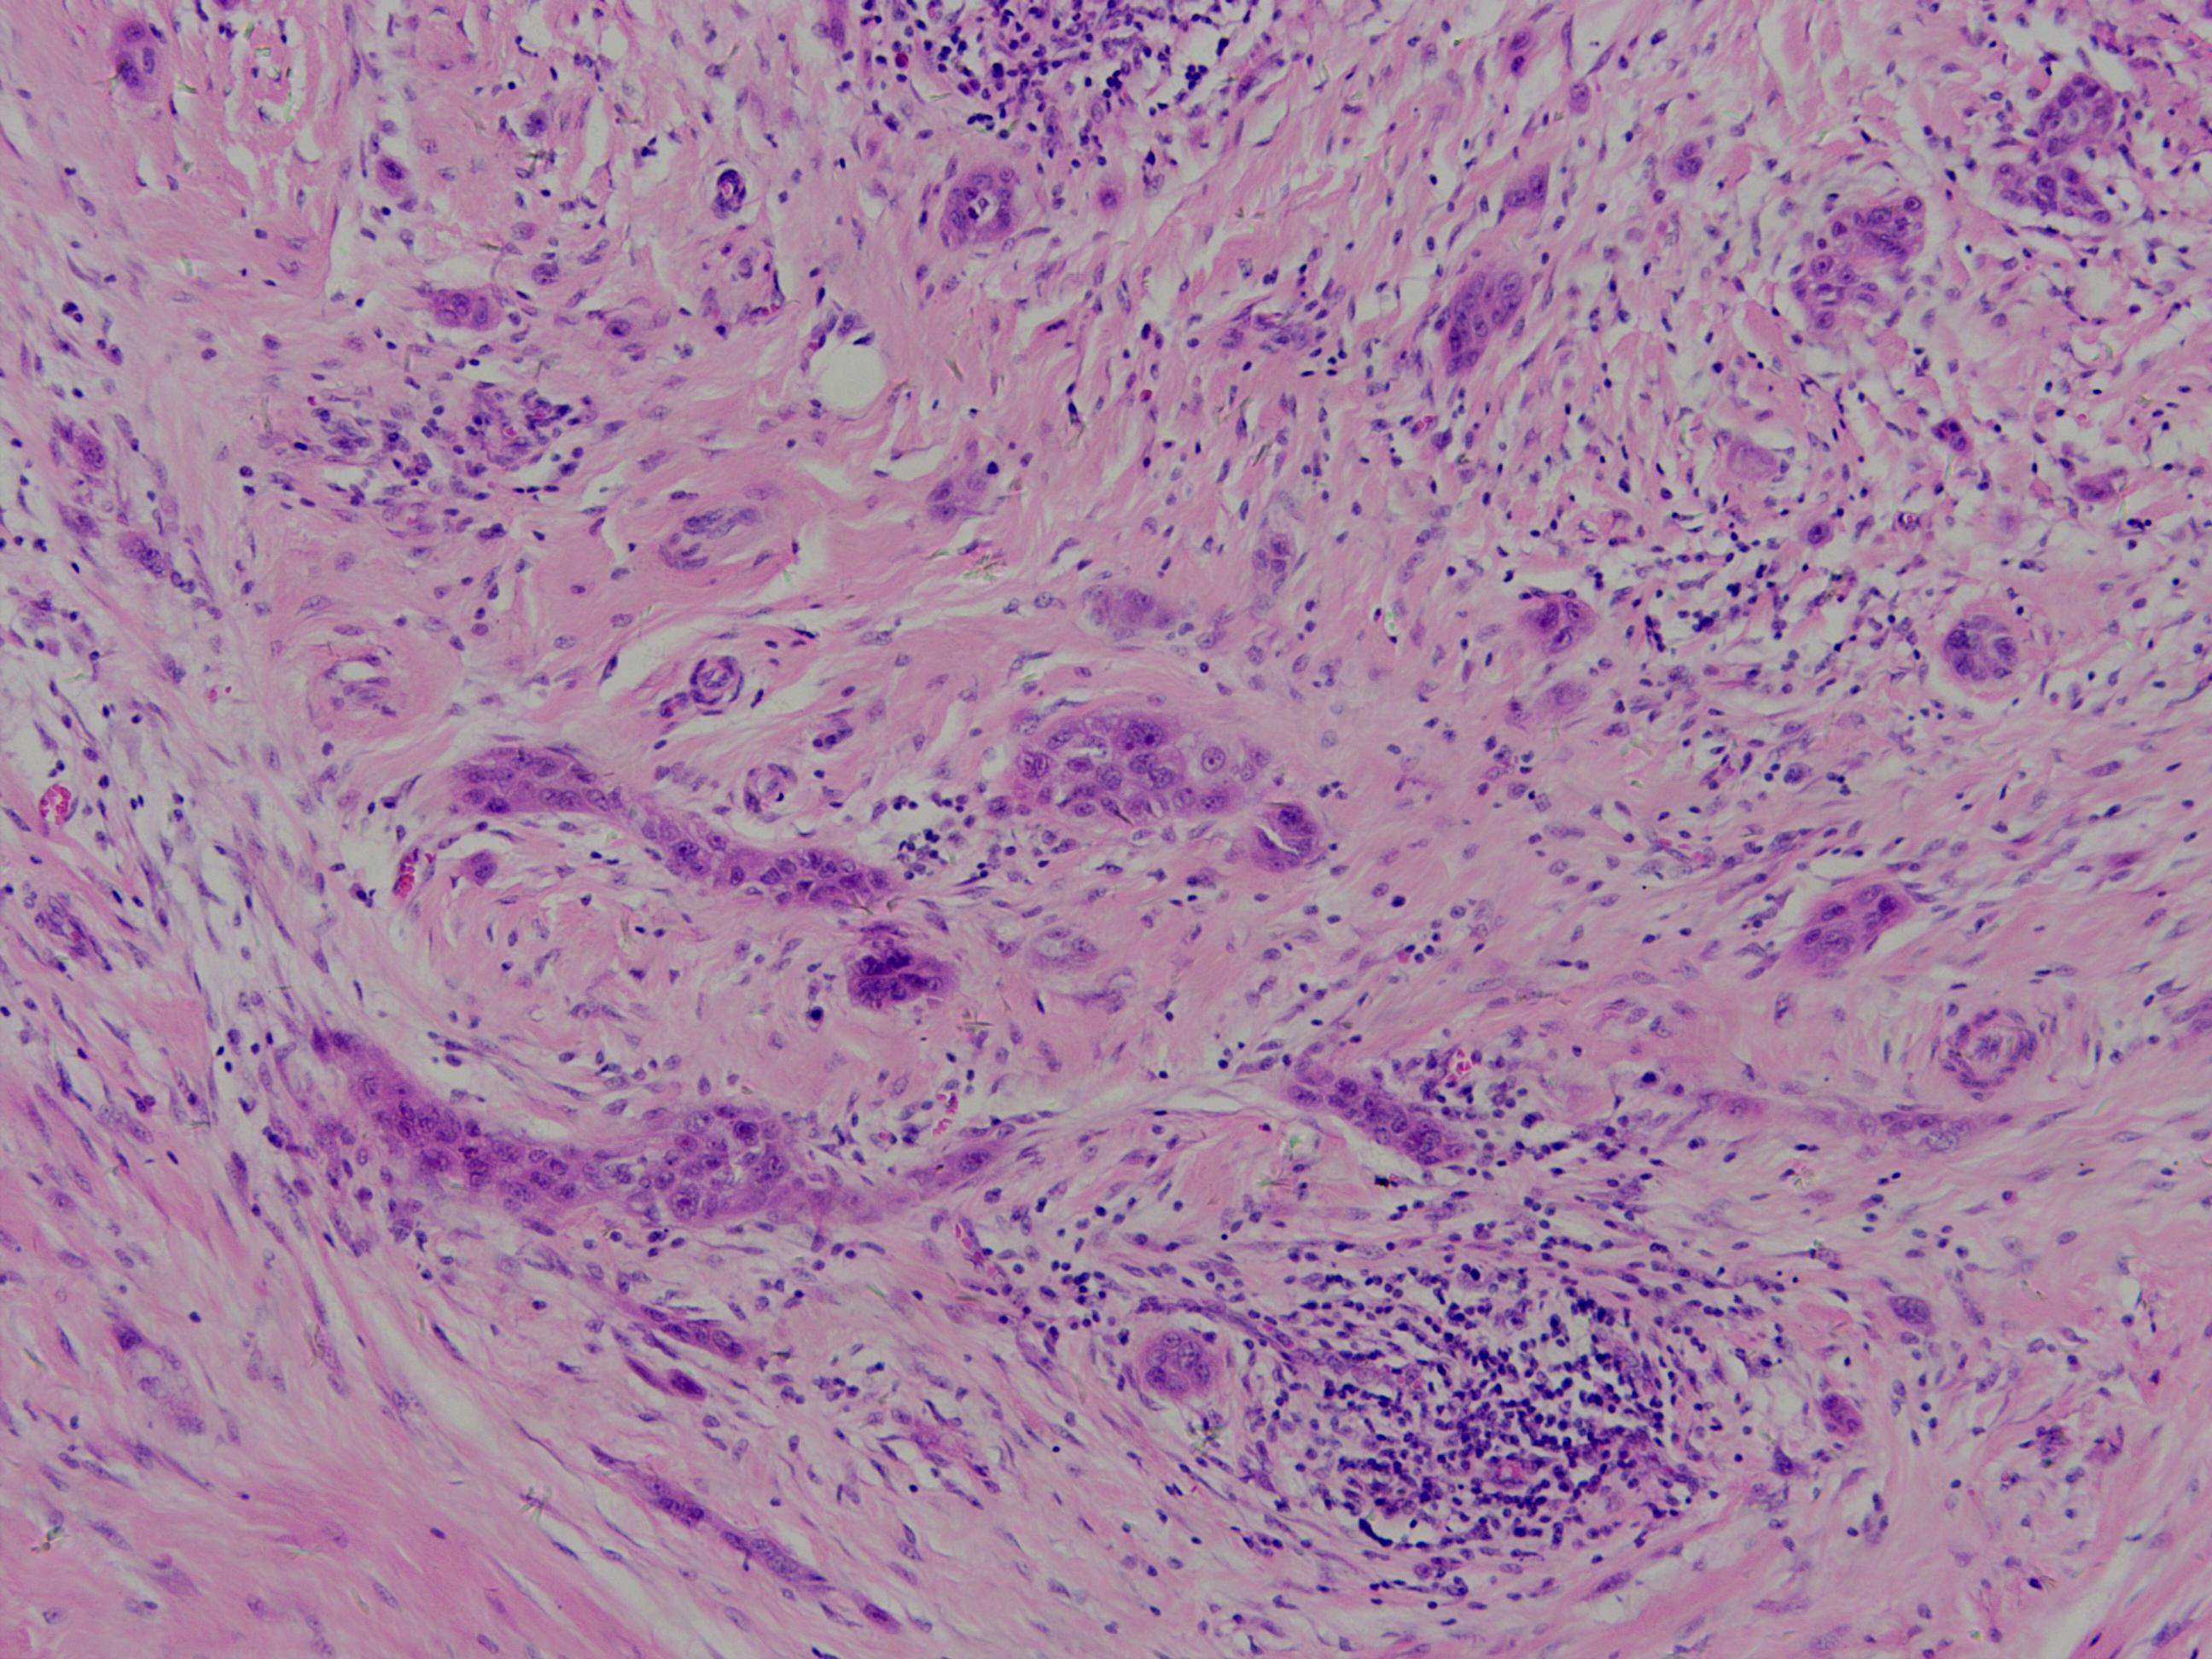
Figure 1. H&E, original magnification ×100.
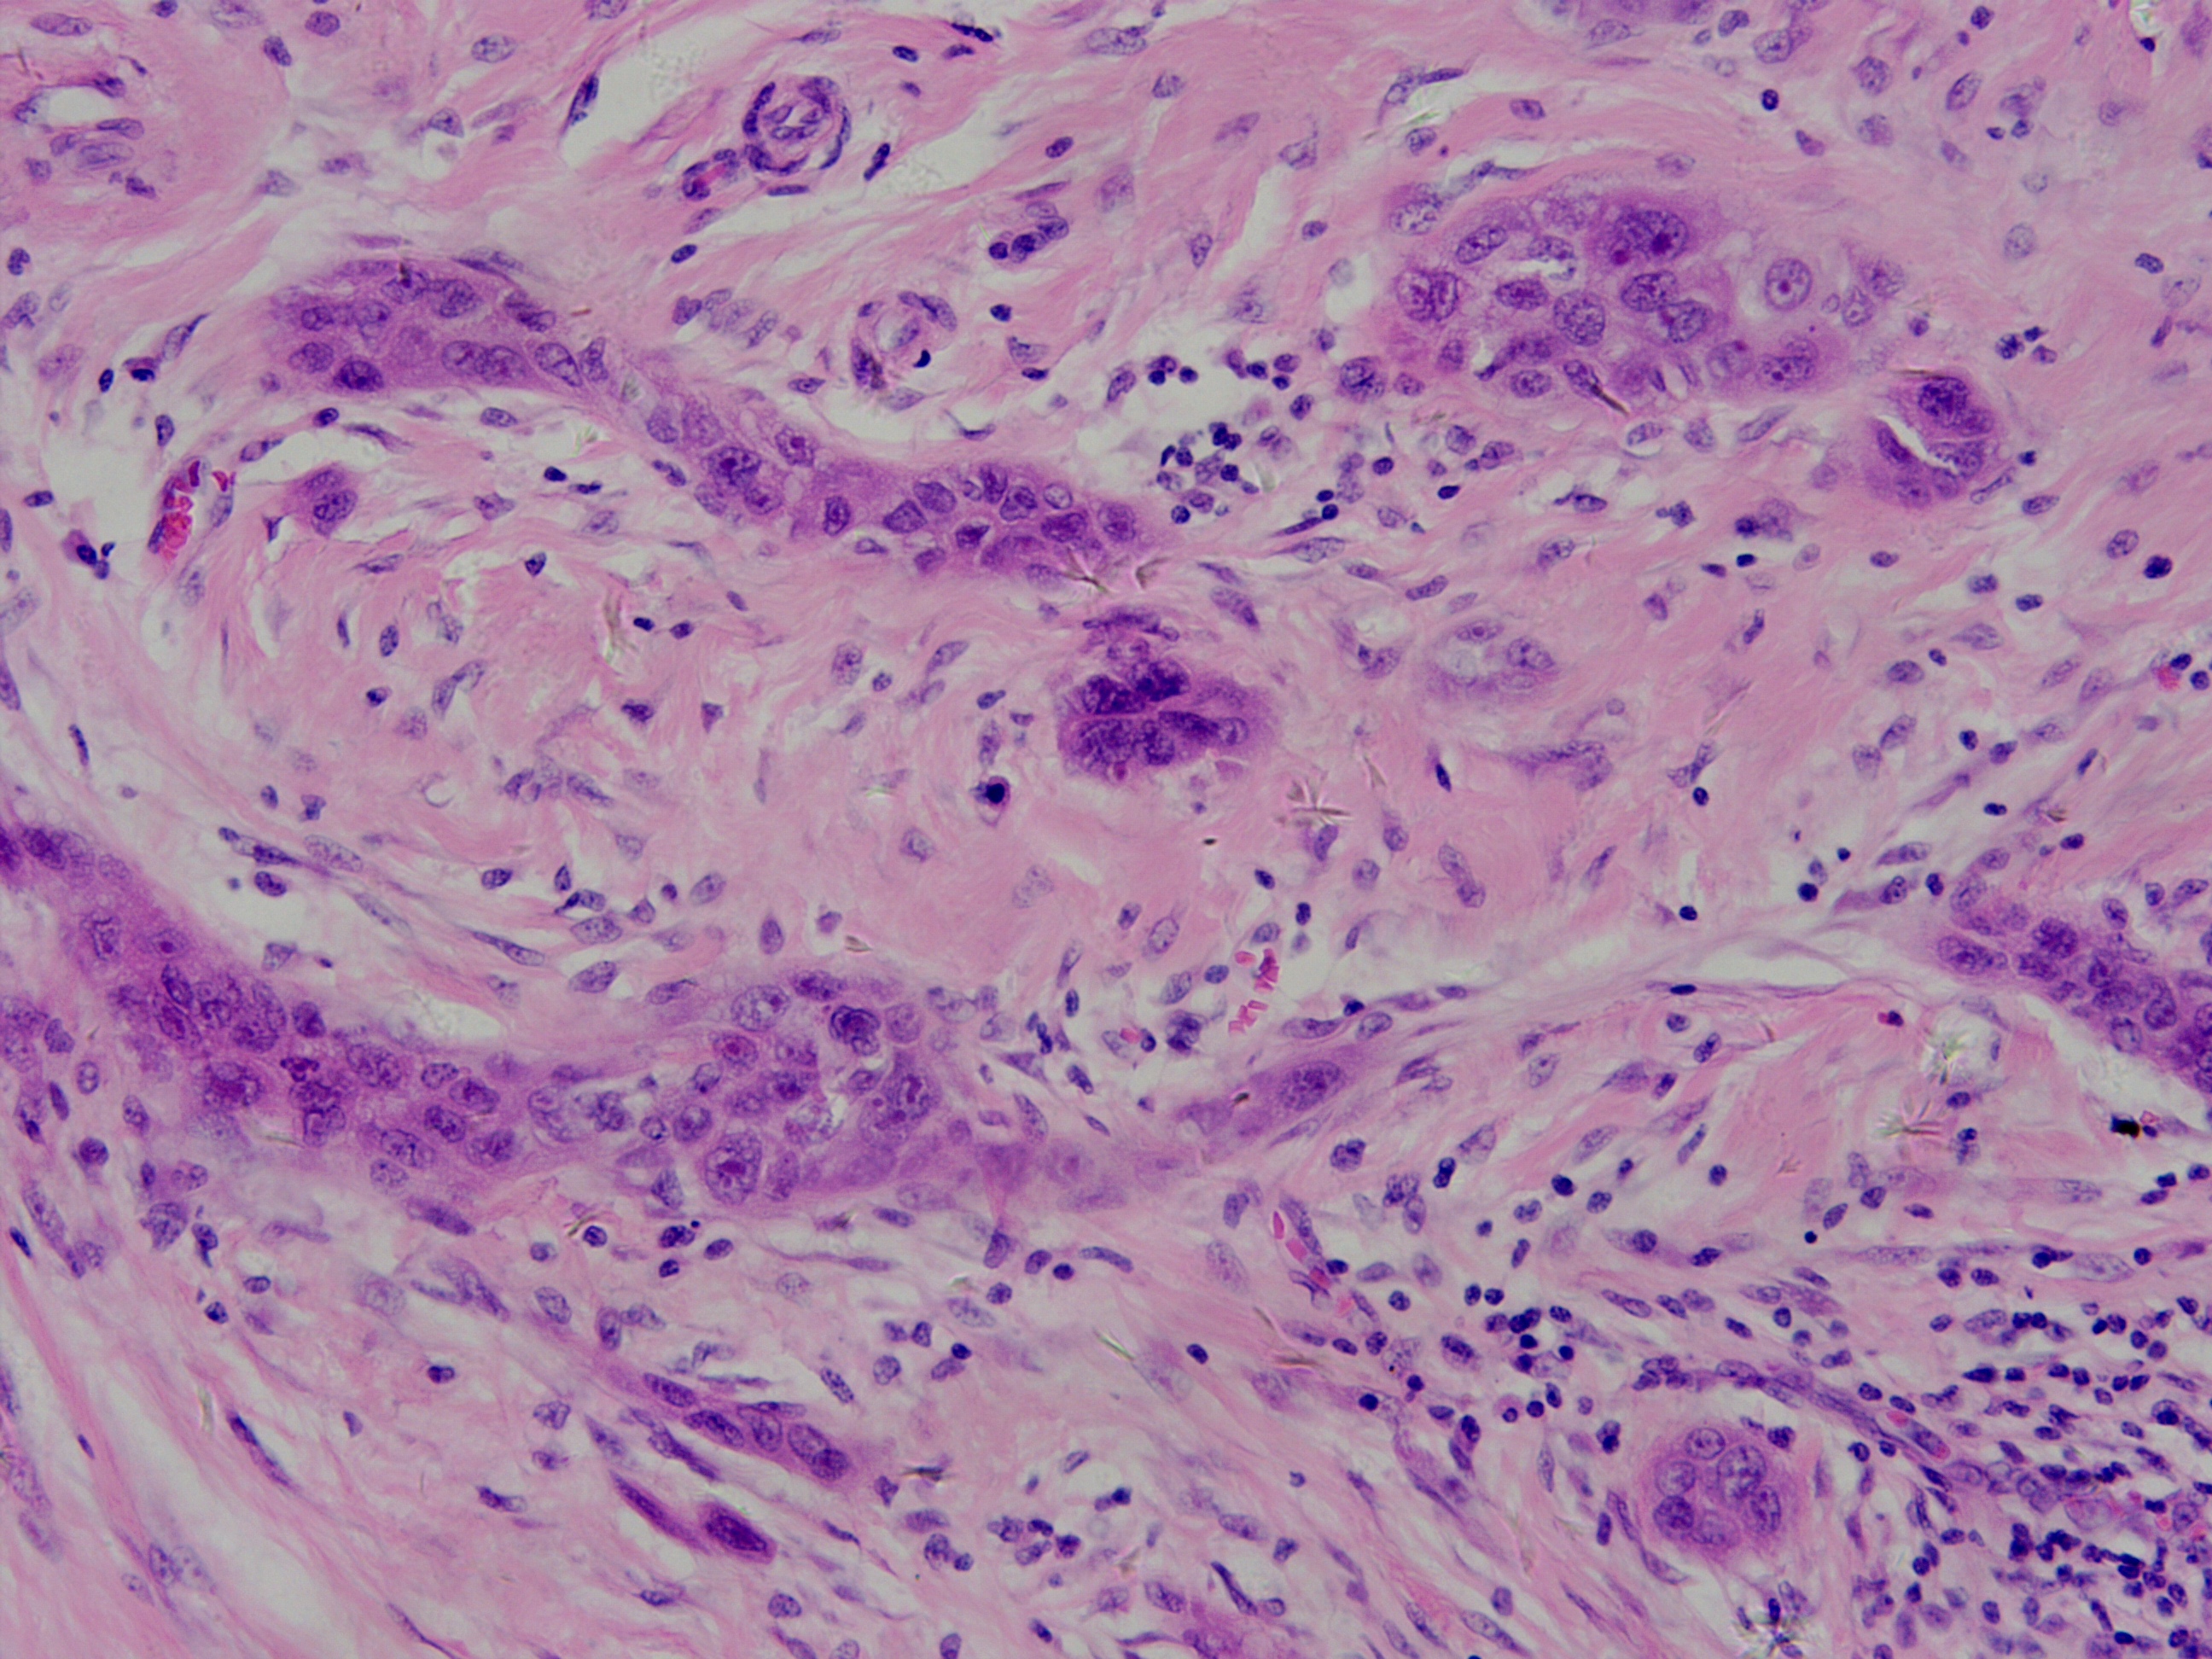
Figure 2. H&E, original magnification ×200.
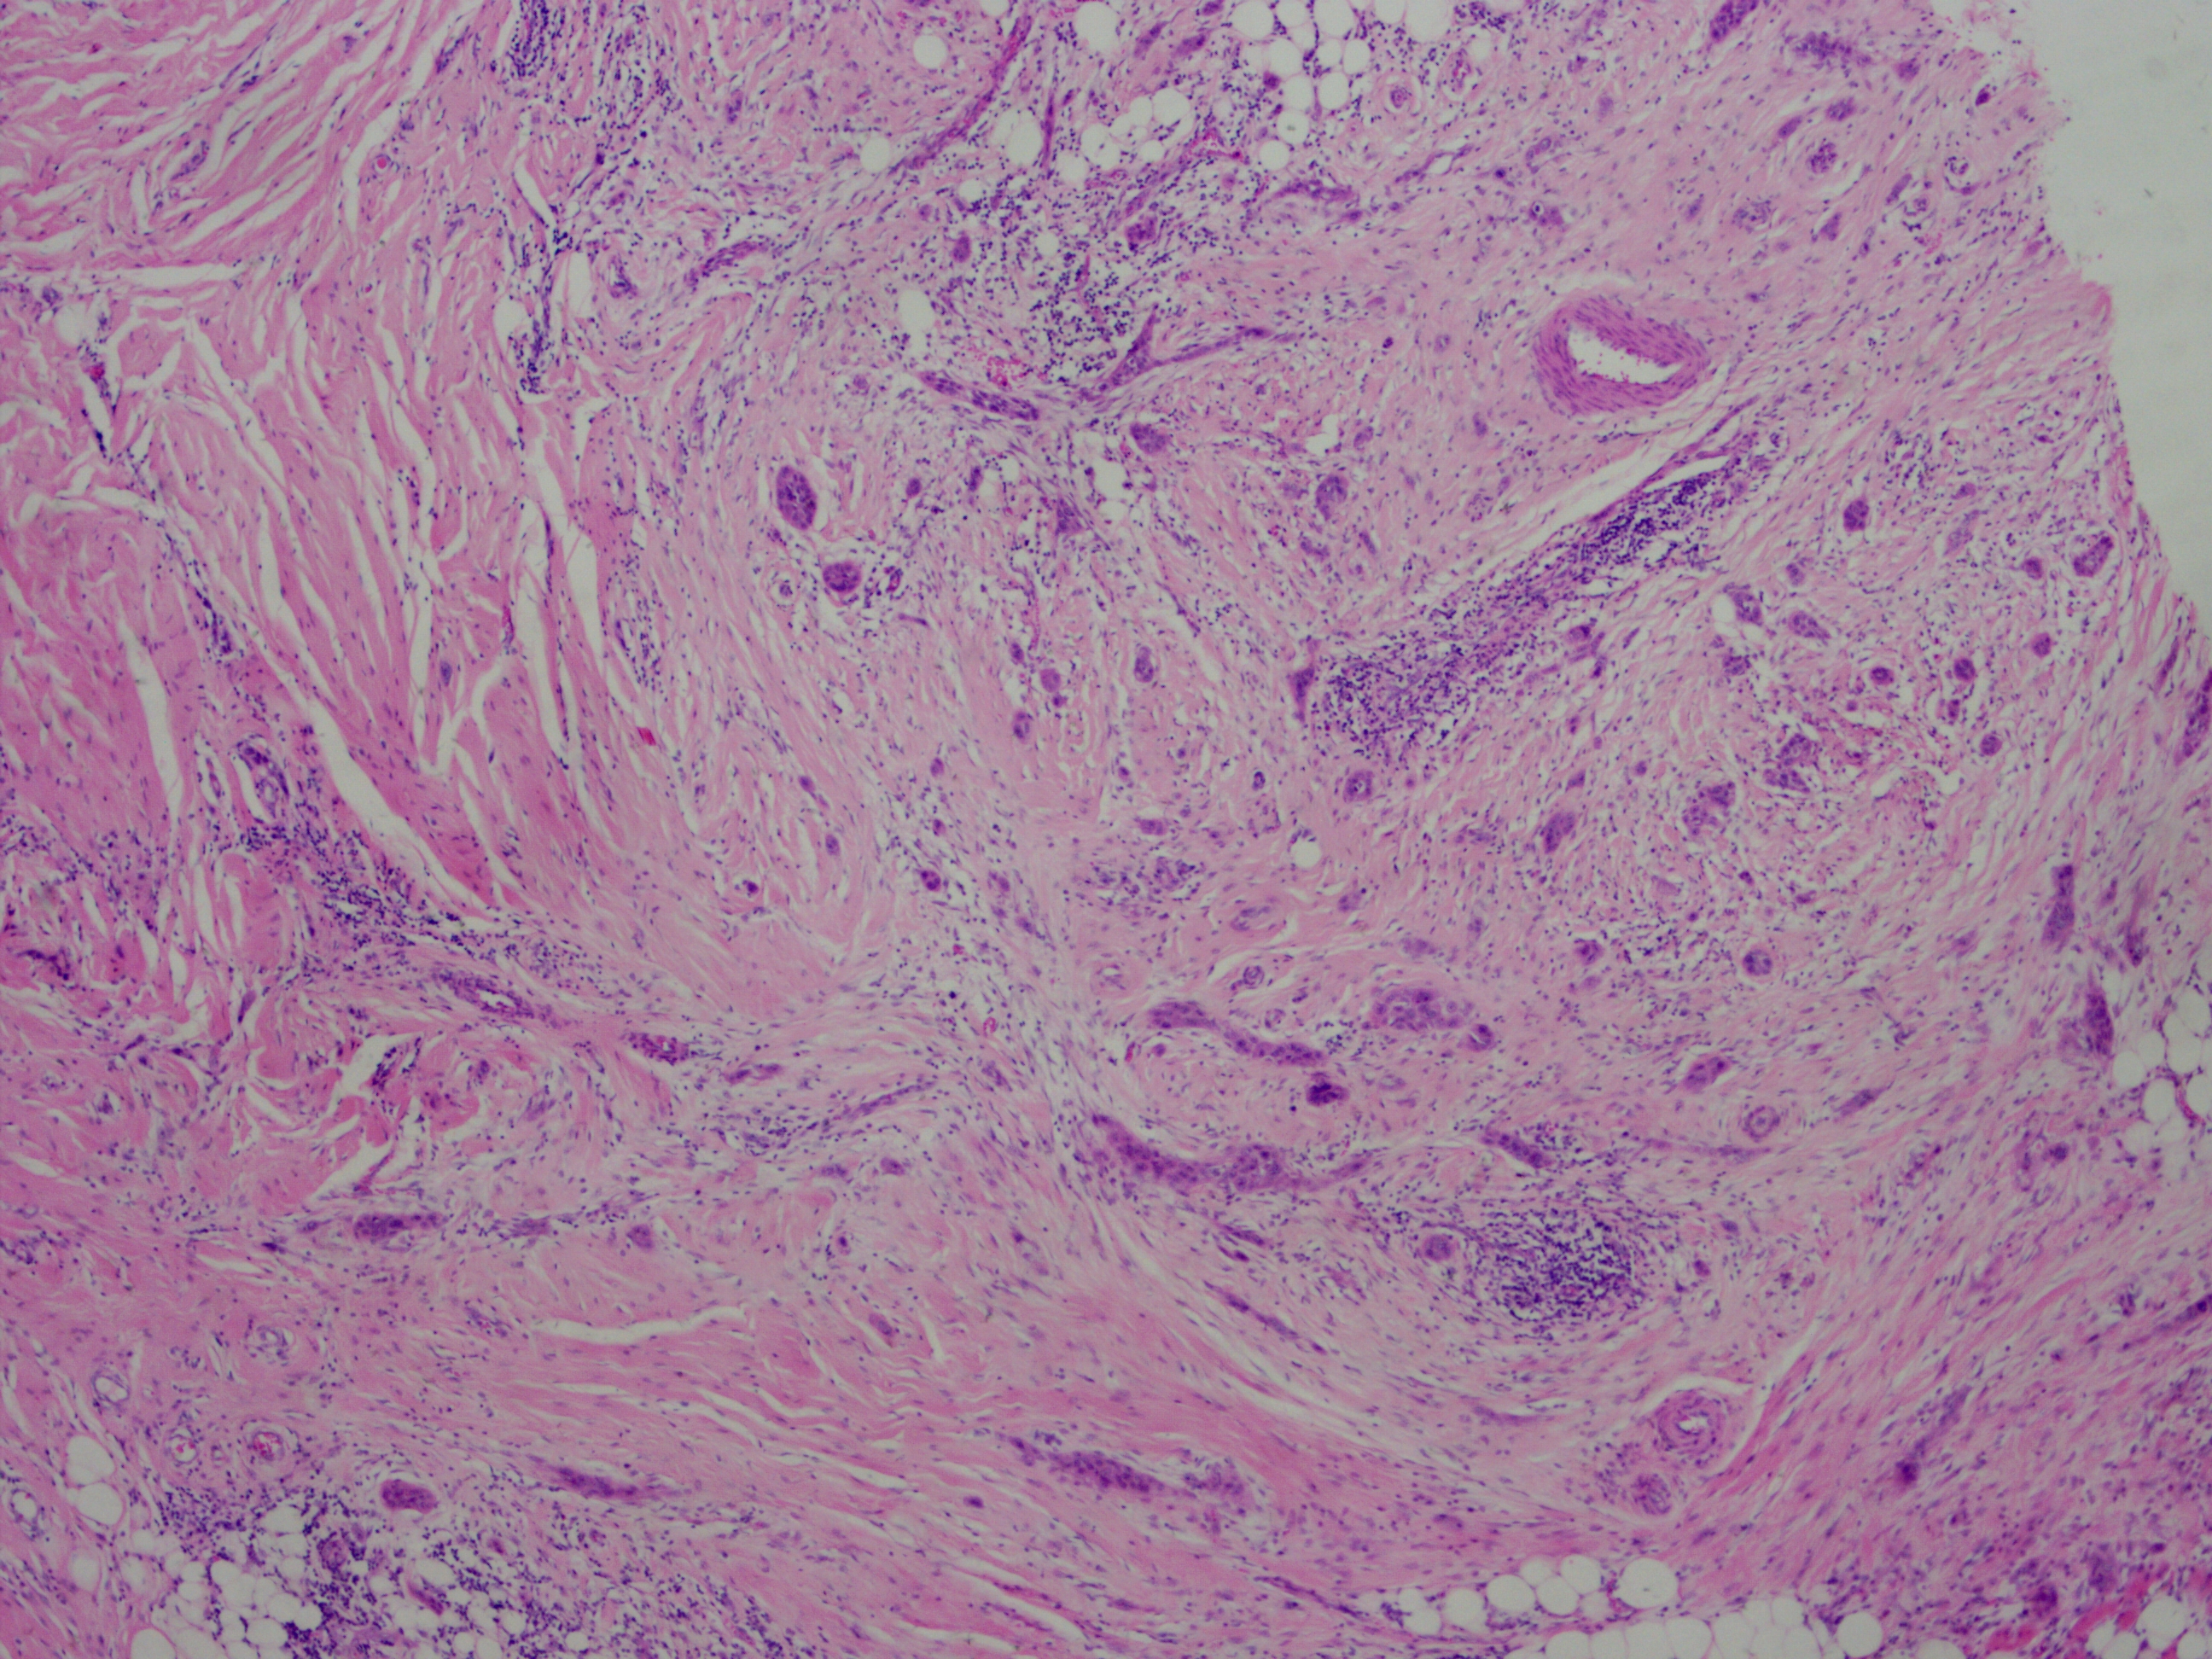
Figure 3. H&E, original magnification ×40.
H&E section from the tongue showing the center of the lesion.
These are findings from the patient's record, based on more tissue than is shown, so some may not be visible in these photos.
The diagnosis is poorly differentiated squamous cell carcinoma (G3). The record also documents perineural invasion and lymph node metastasis. The record does not list vascular invasion. The record gives the resection margin as clear of tumor.